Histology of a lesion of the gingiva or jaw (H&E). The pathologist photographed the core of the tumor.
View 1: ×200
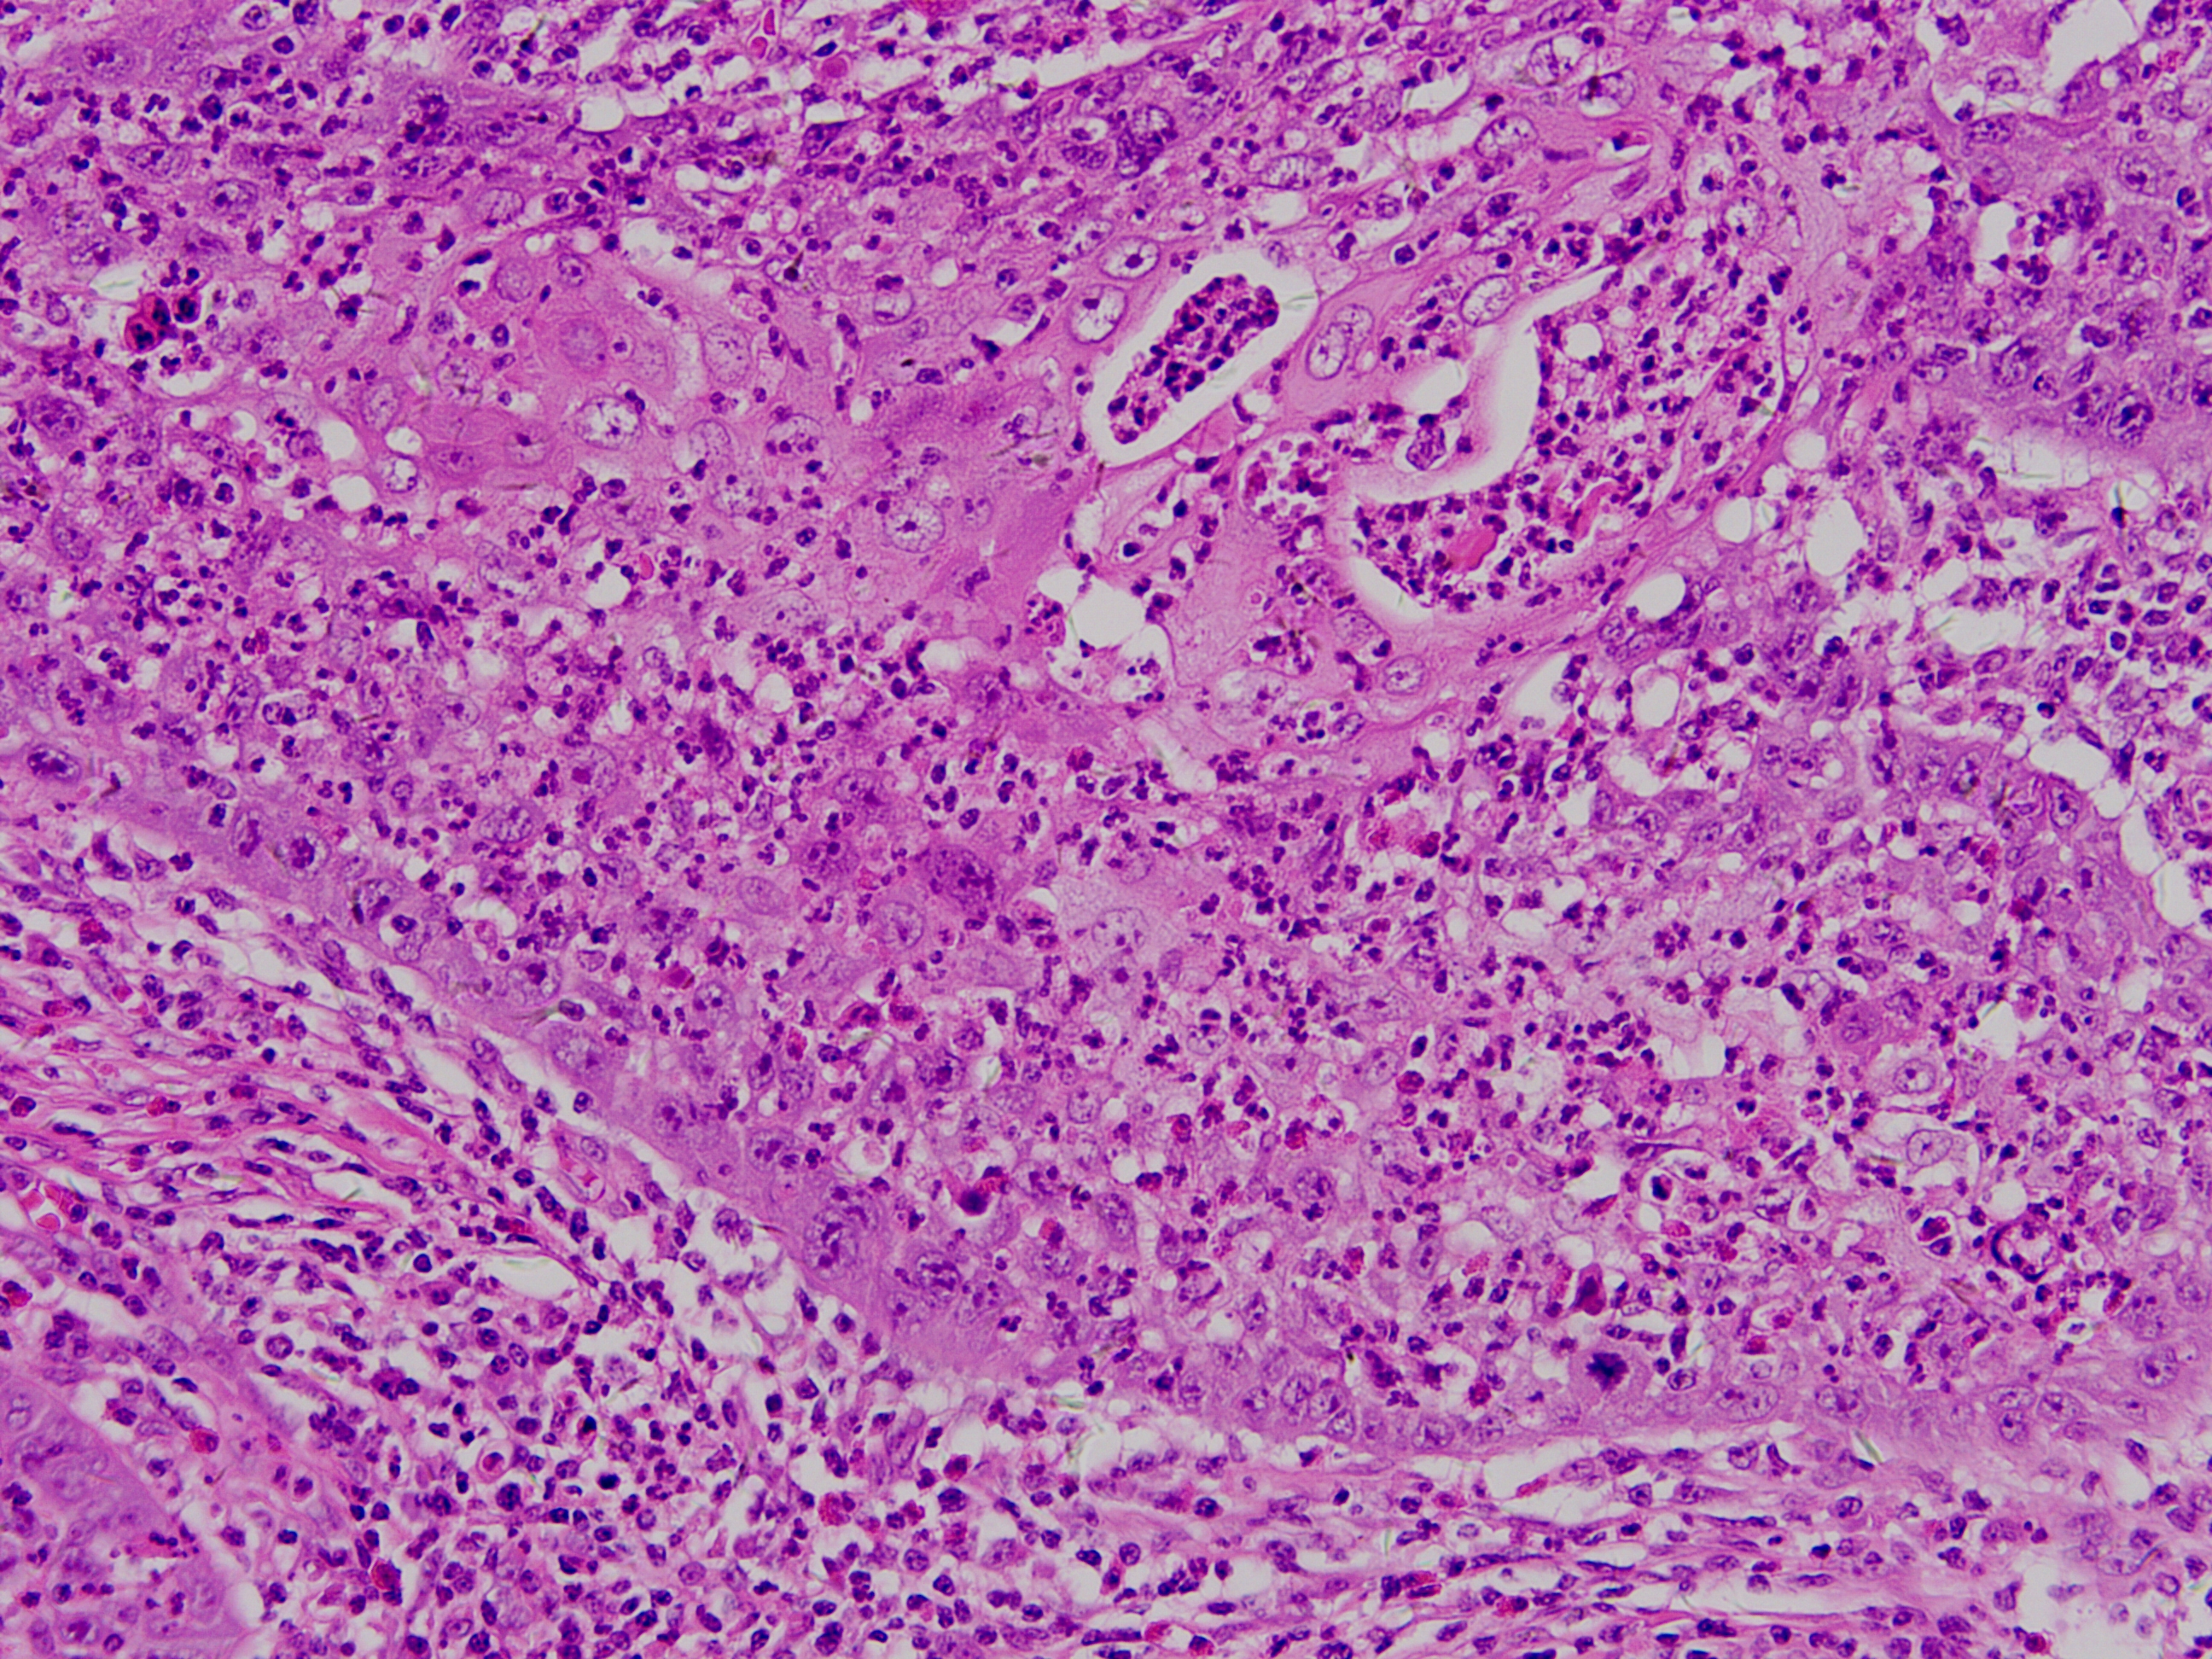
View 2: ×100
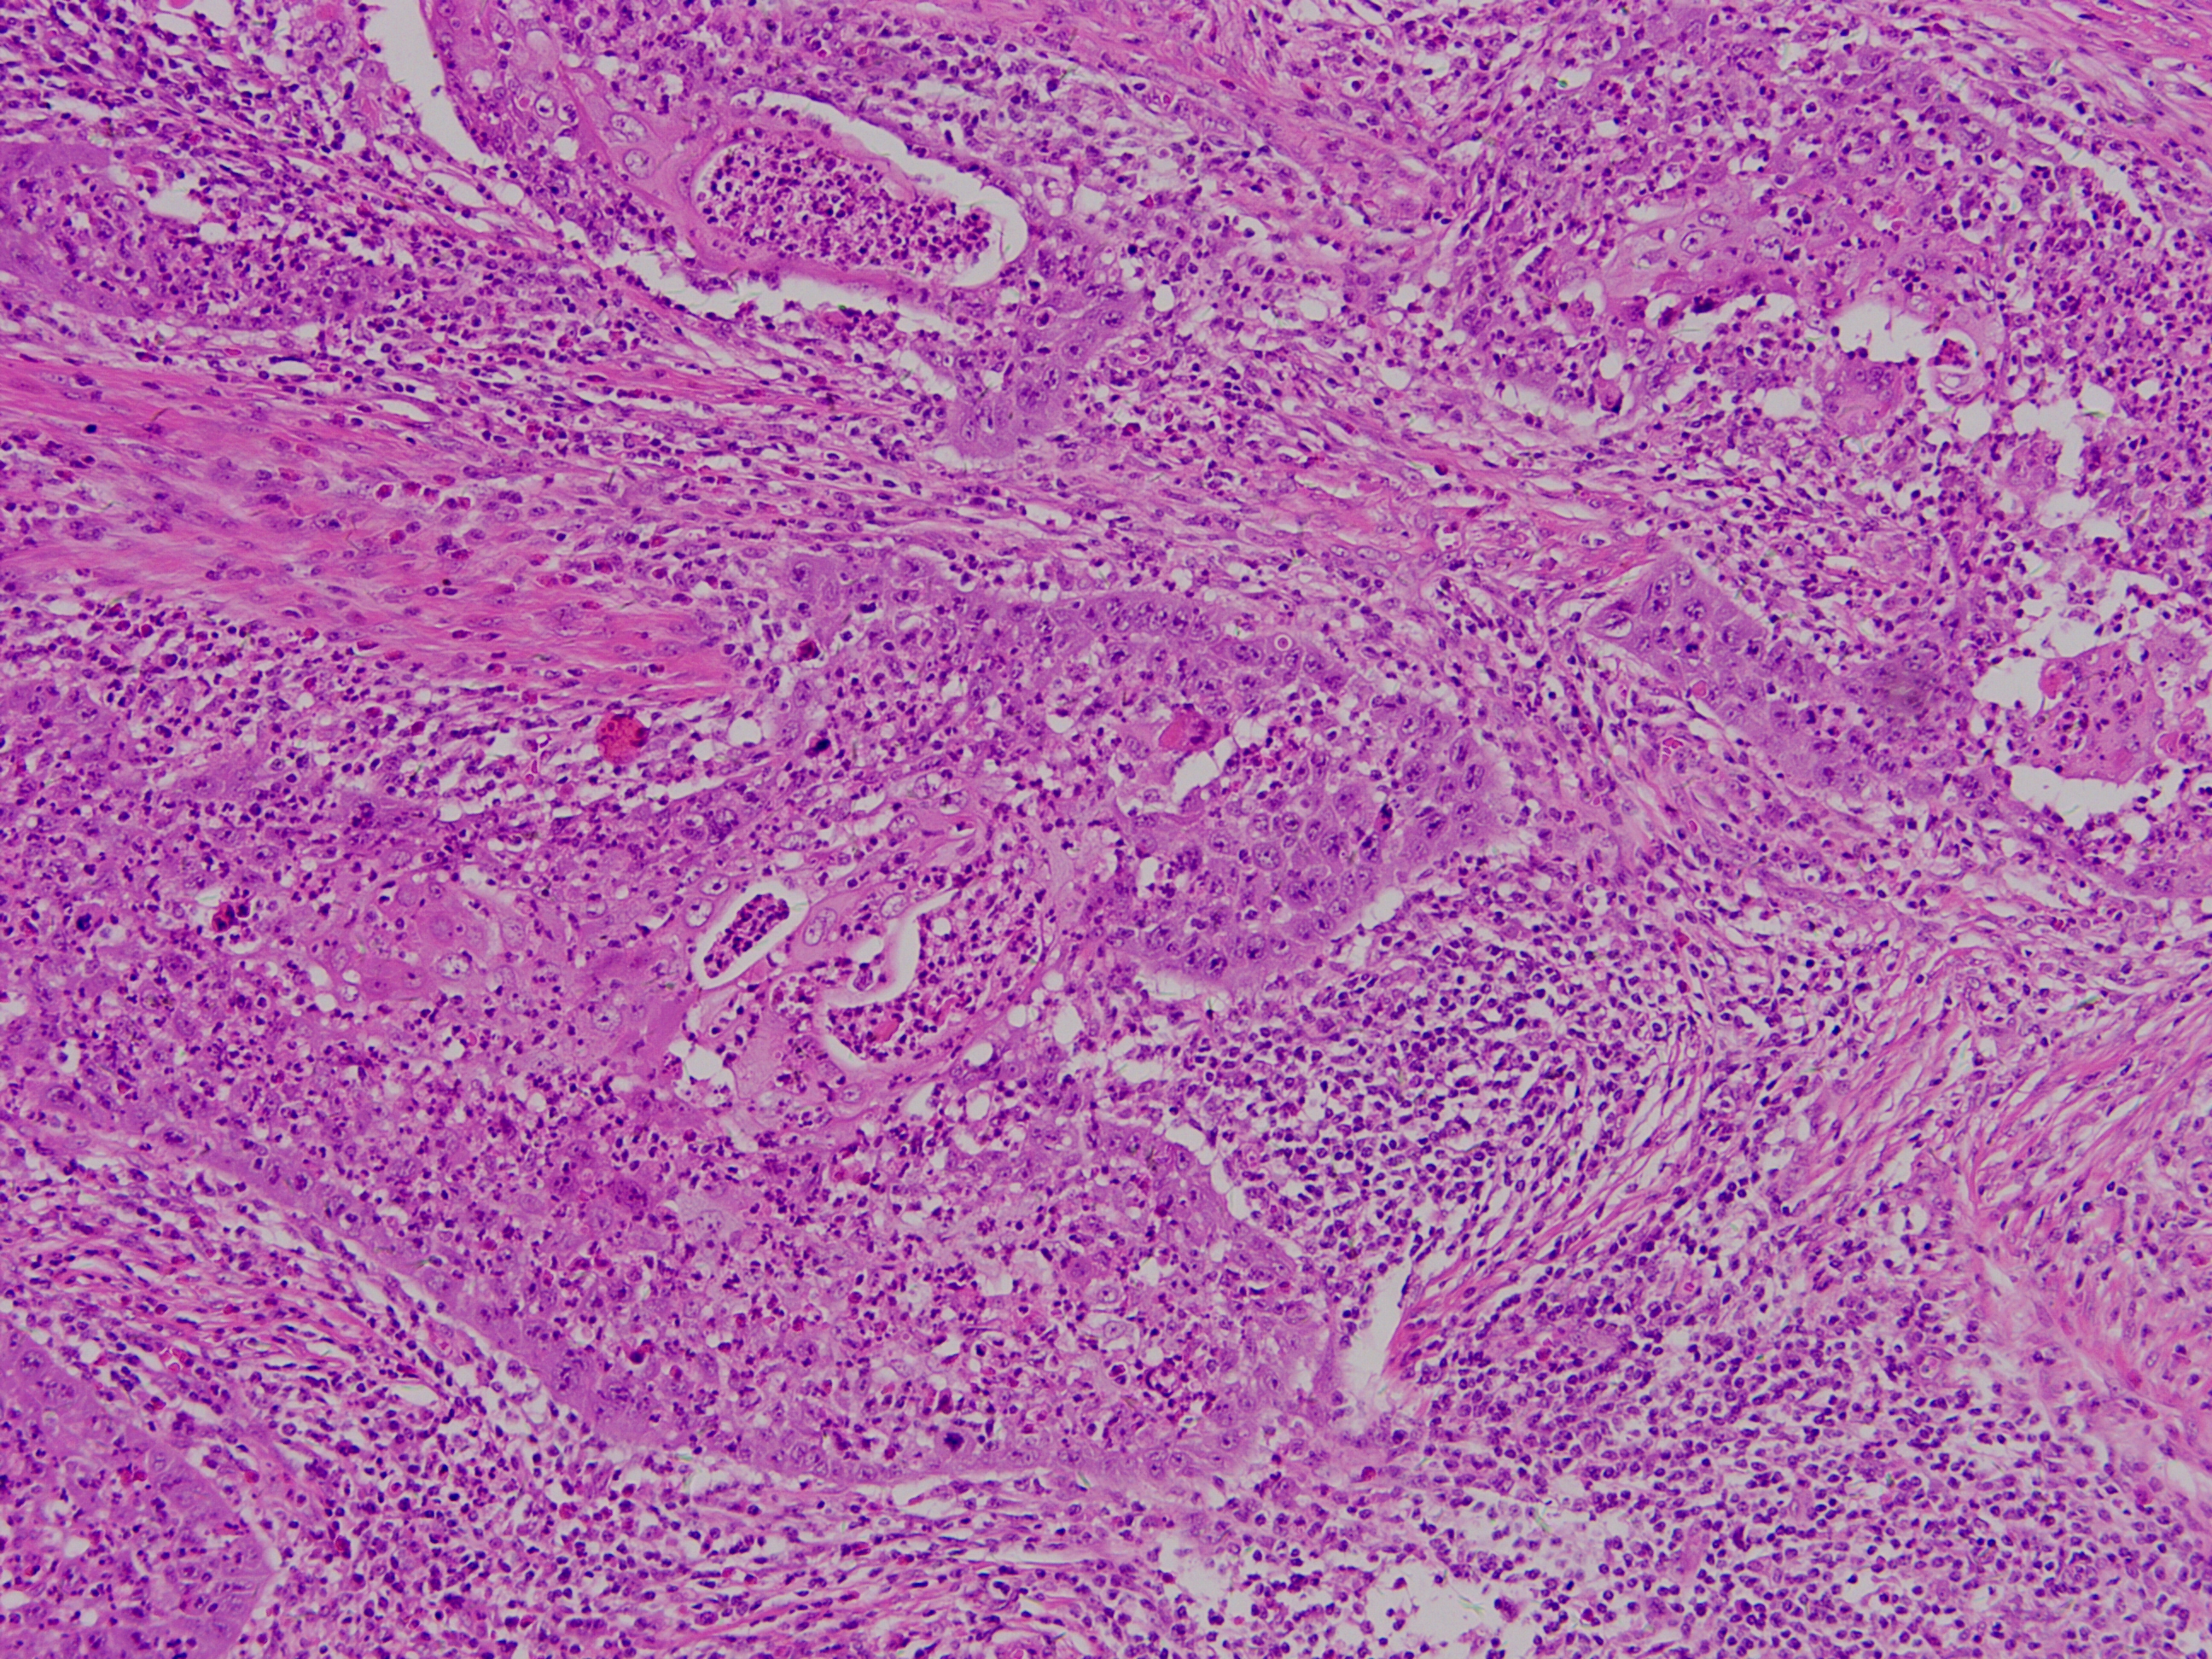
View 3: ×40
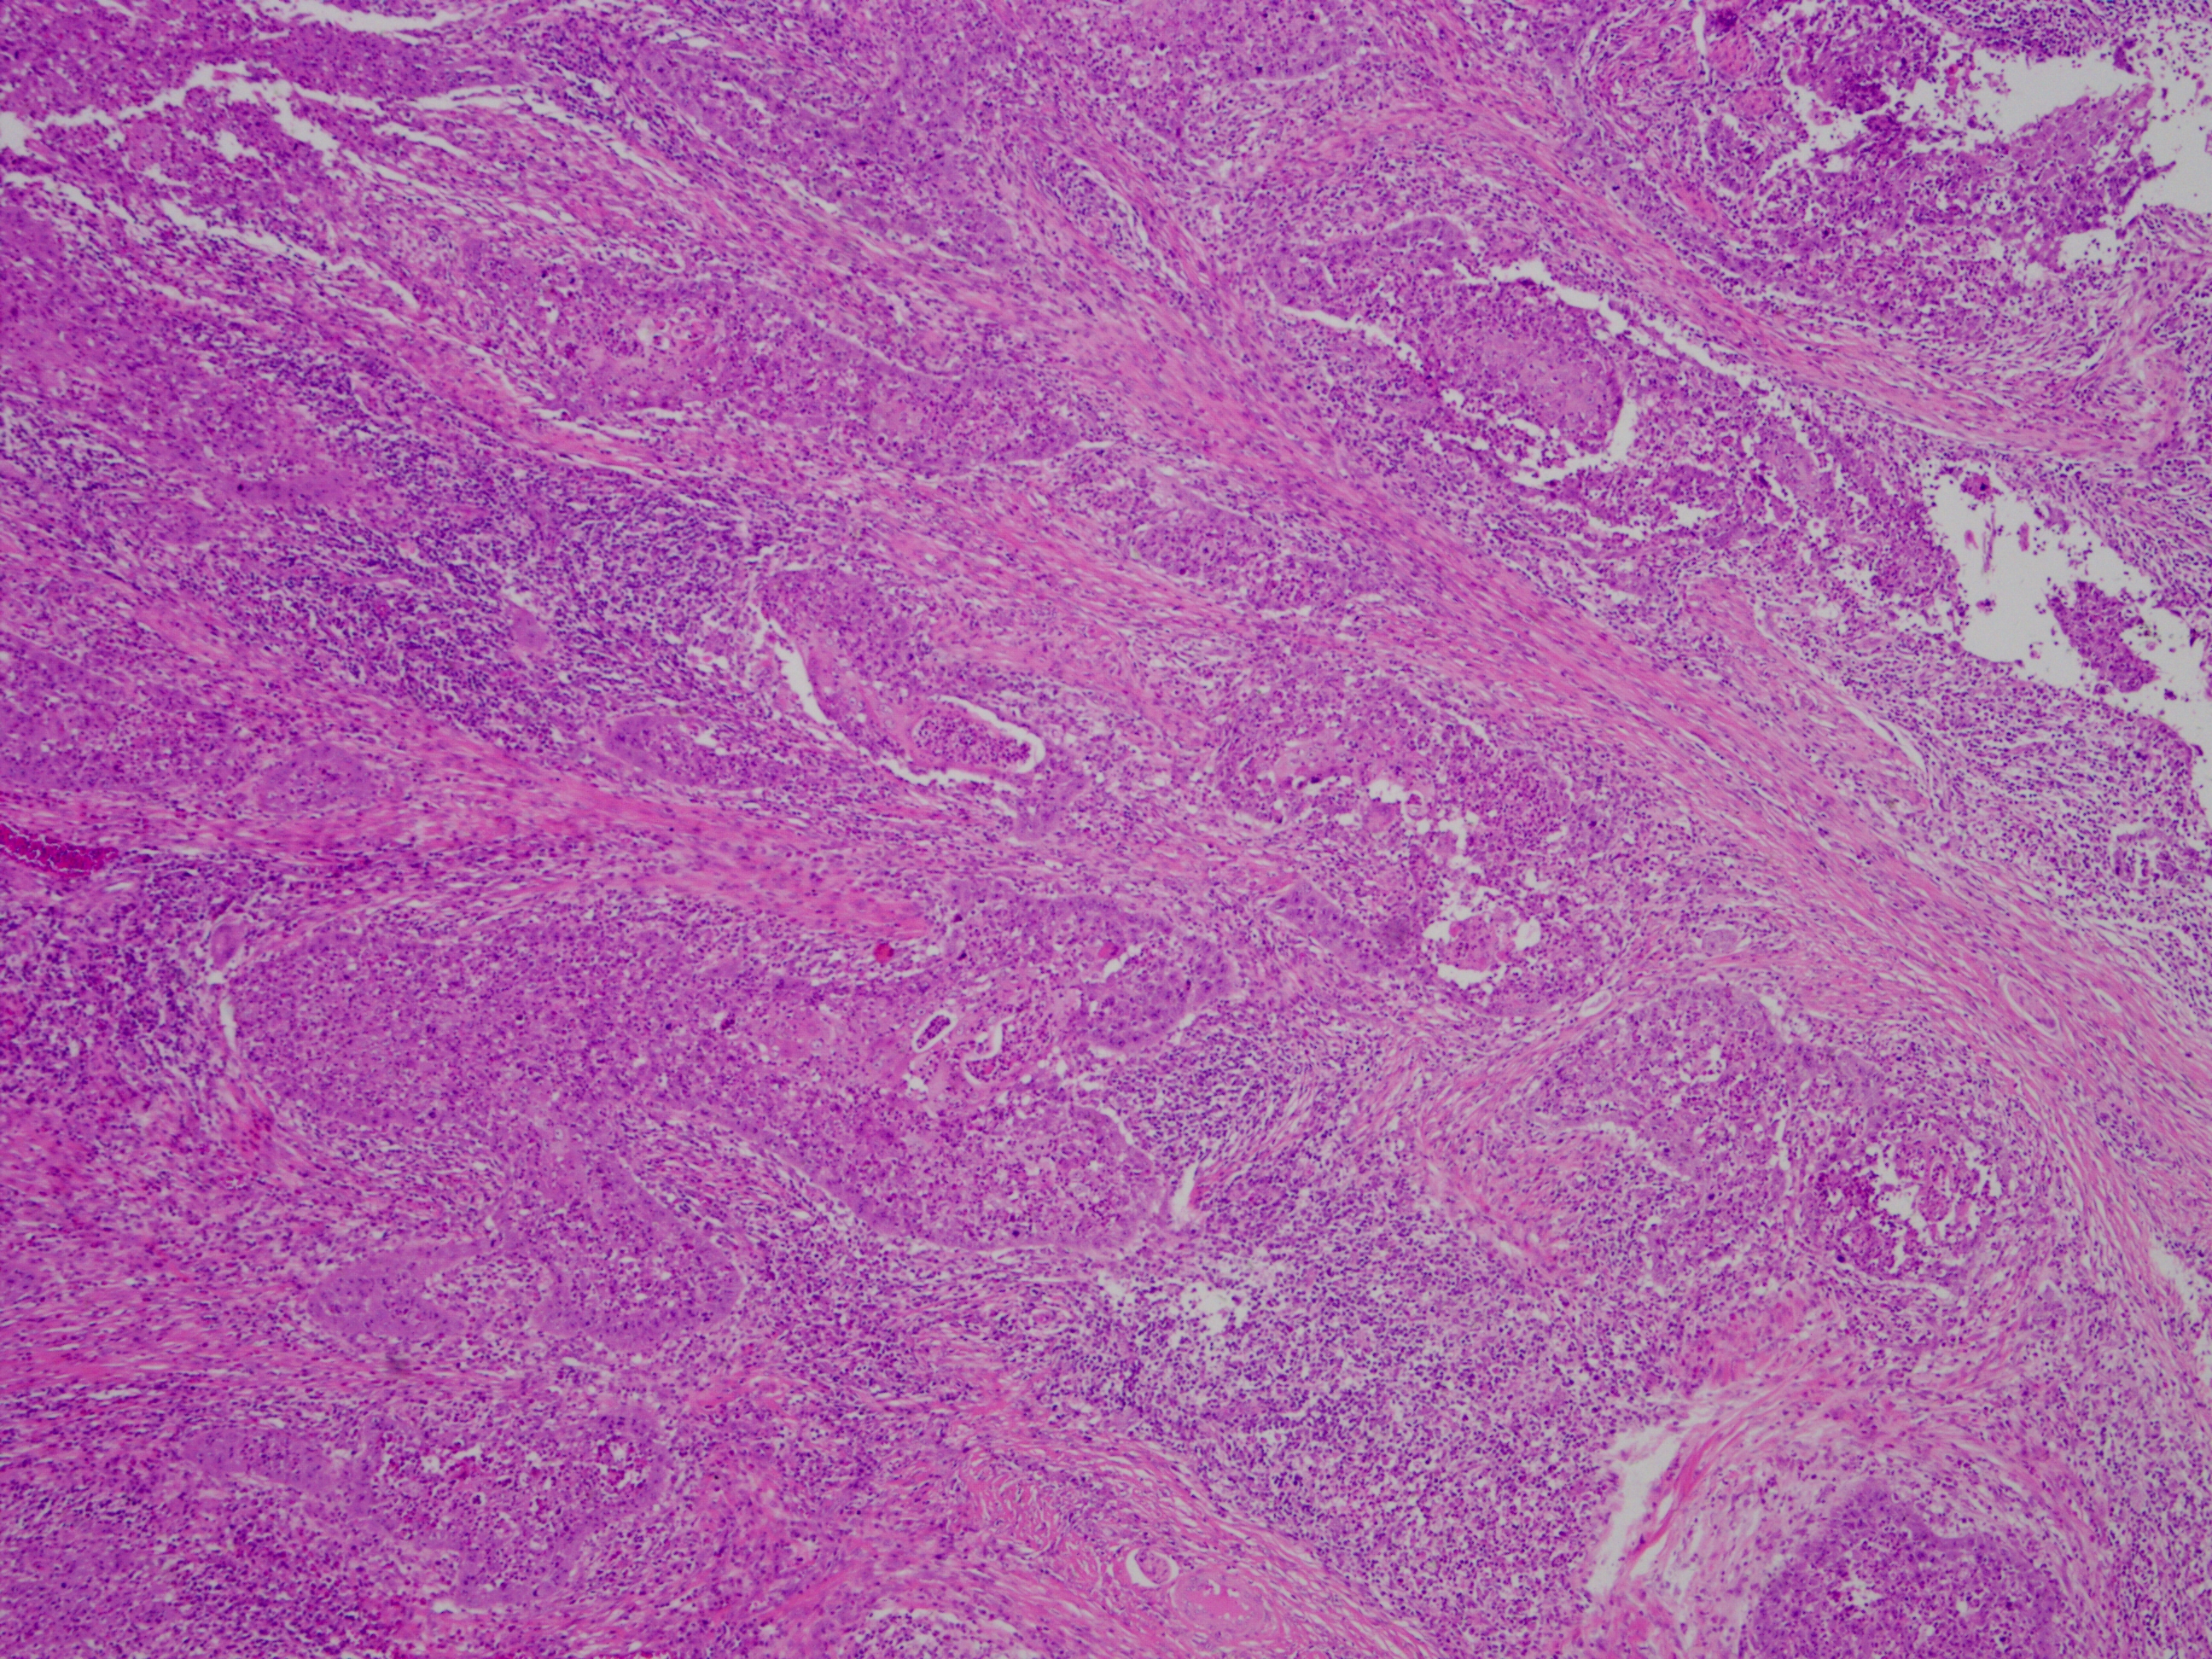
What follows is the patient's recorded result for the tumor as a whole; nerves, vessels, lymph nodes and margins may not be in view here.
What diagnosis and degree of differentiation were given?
Moderately differentiated squamous cell carcinoma of the gingiva or jaw.
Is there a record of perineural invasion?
No, none was recorded.
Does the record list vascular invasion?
No.
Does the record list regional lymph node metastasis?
No.
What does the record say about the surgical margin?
Clear of tumor.